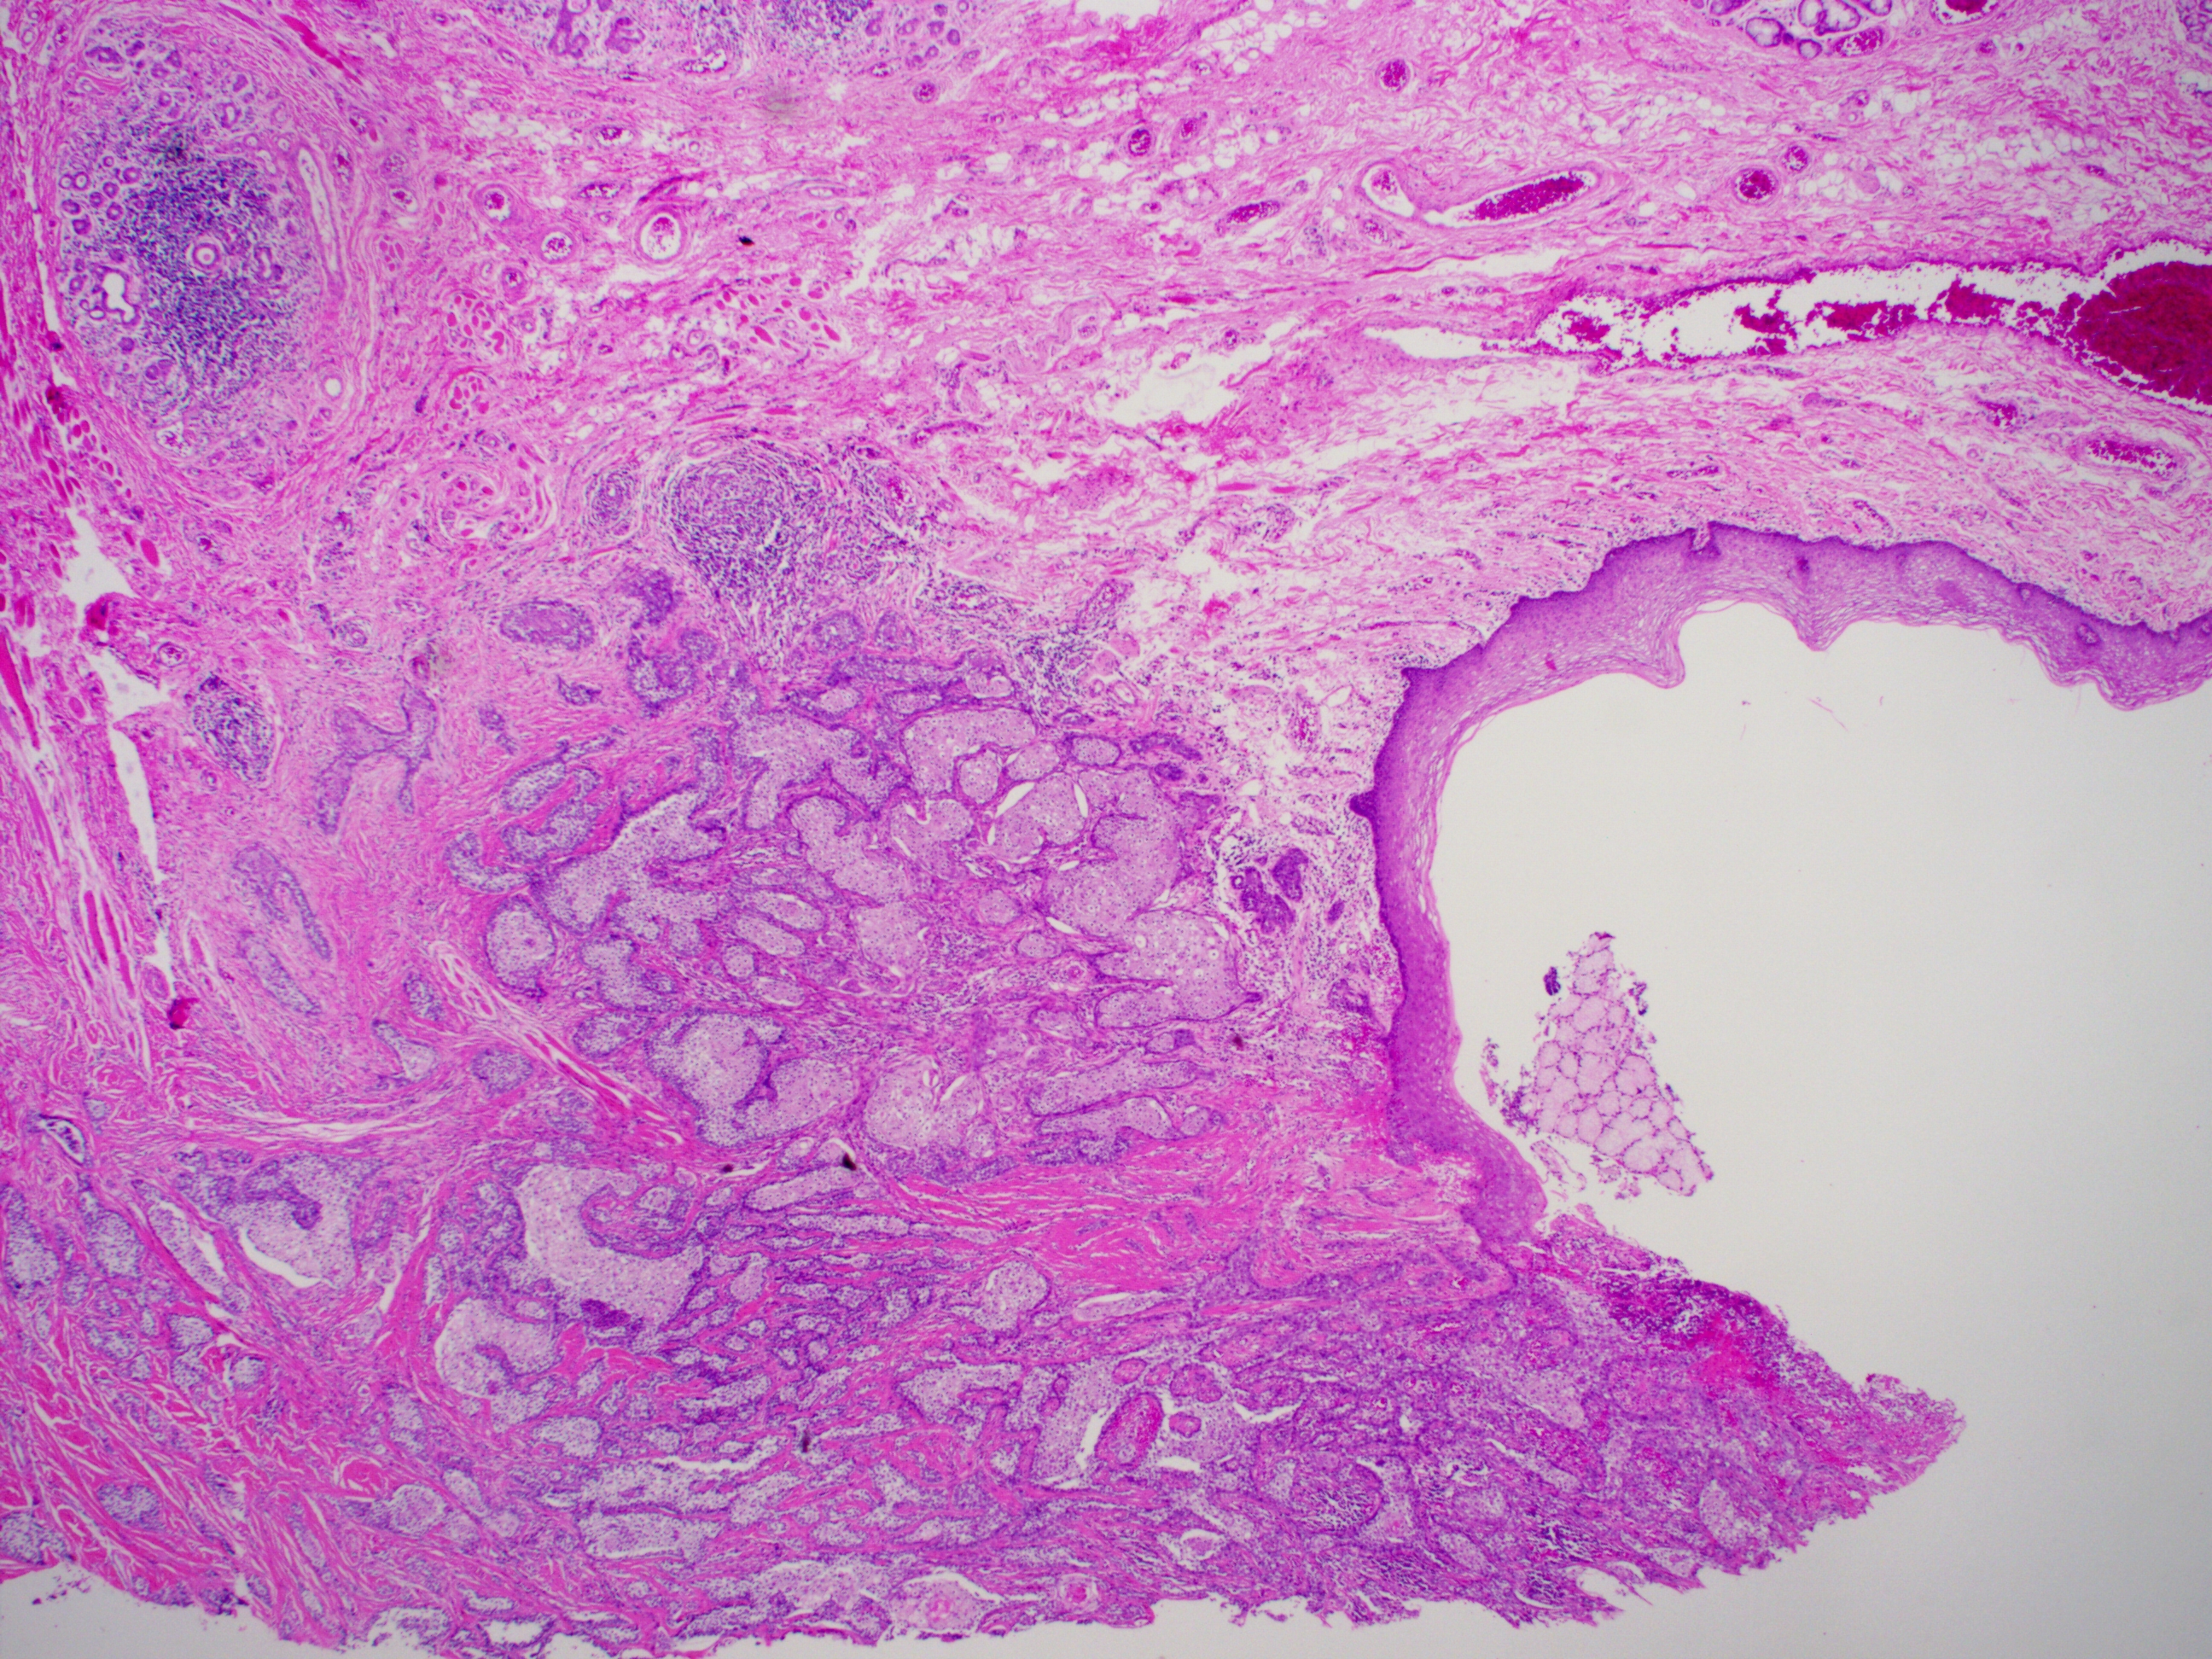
Image 1: H&E stain, 2x objective.
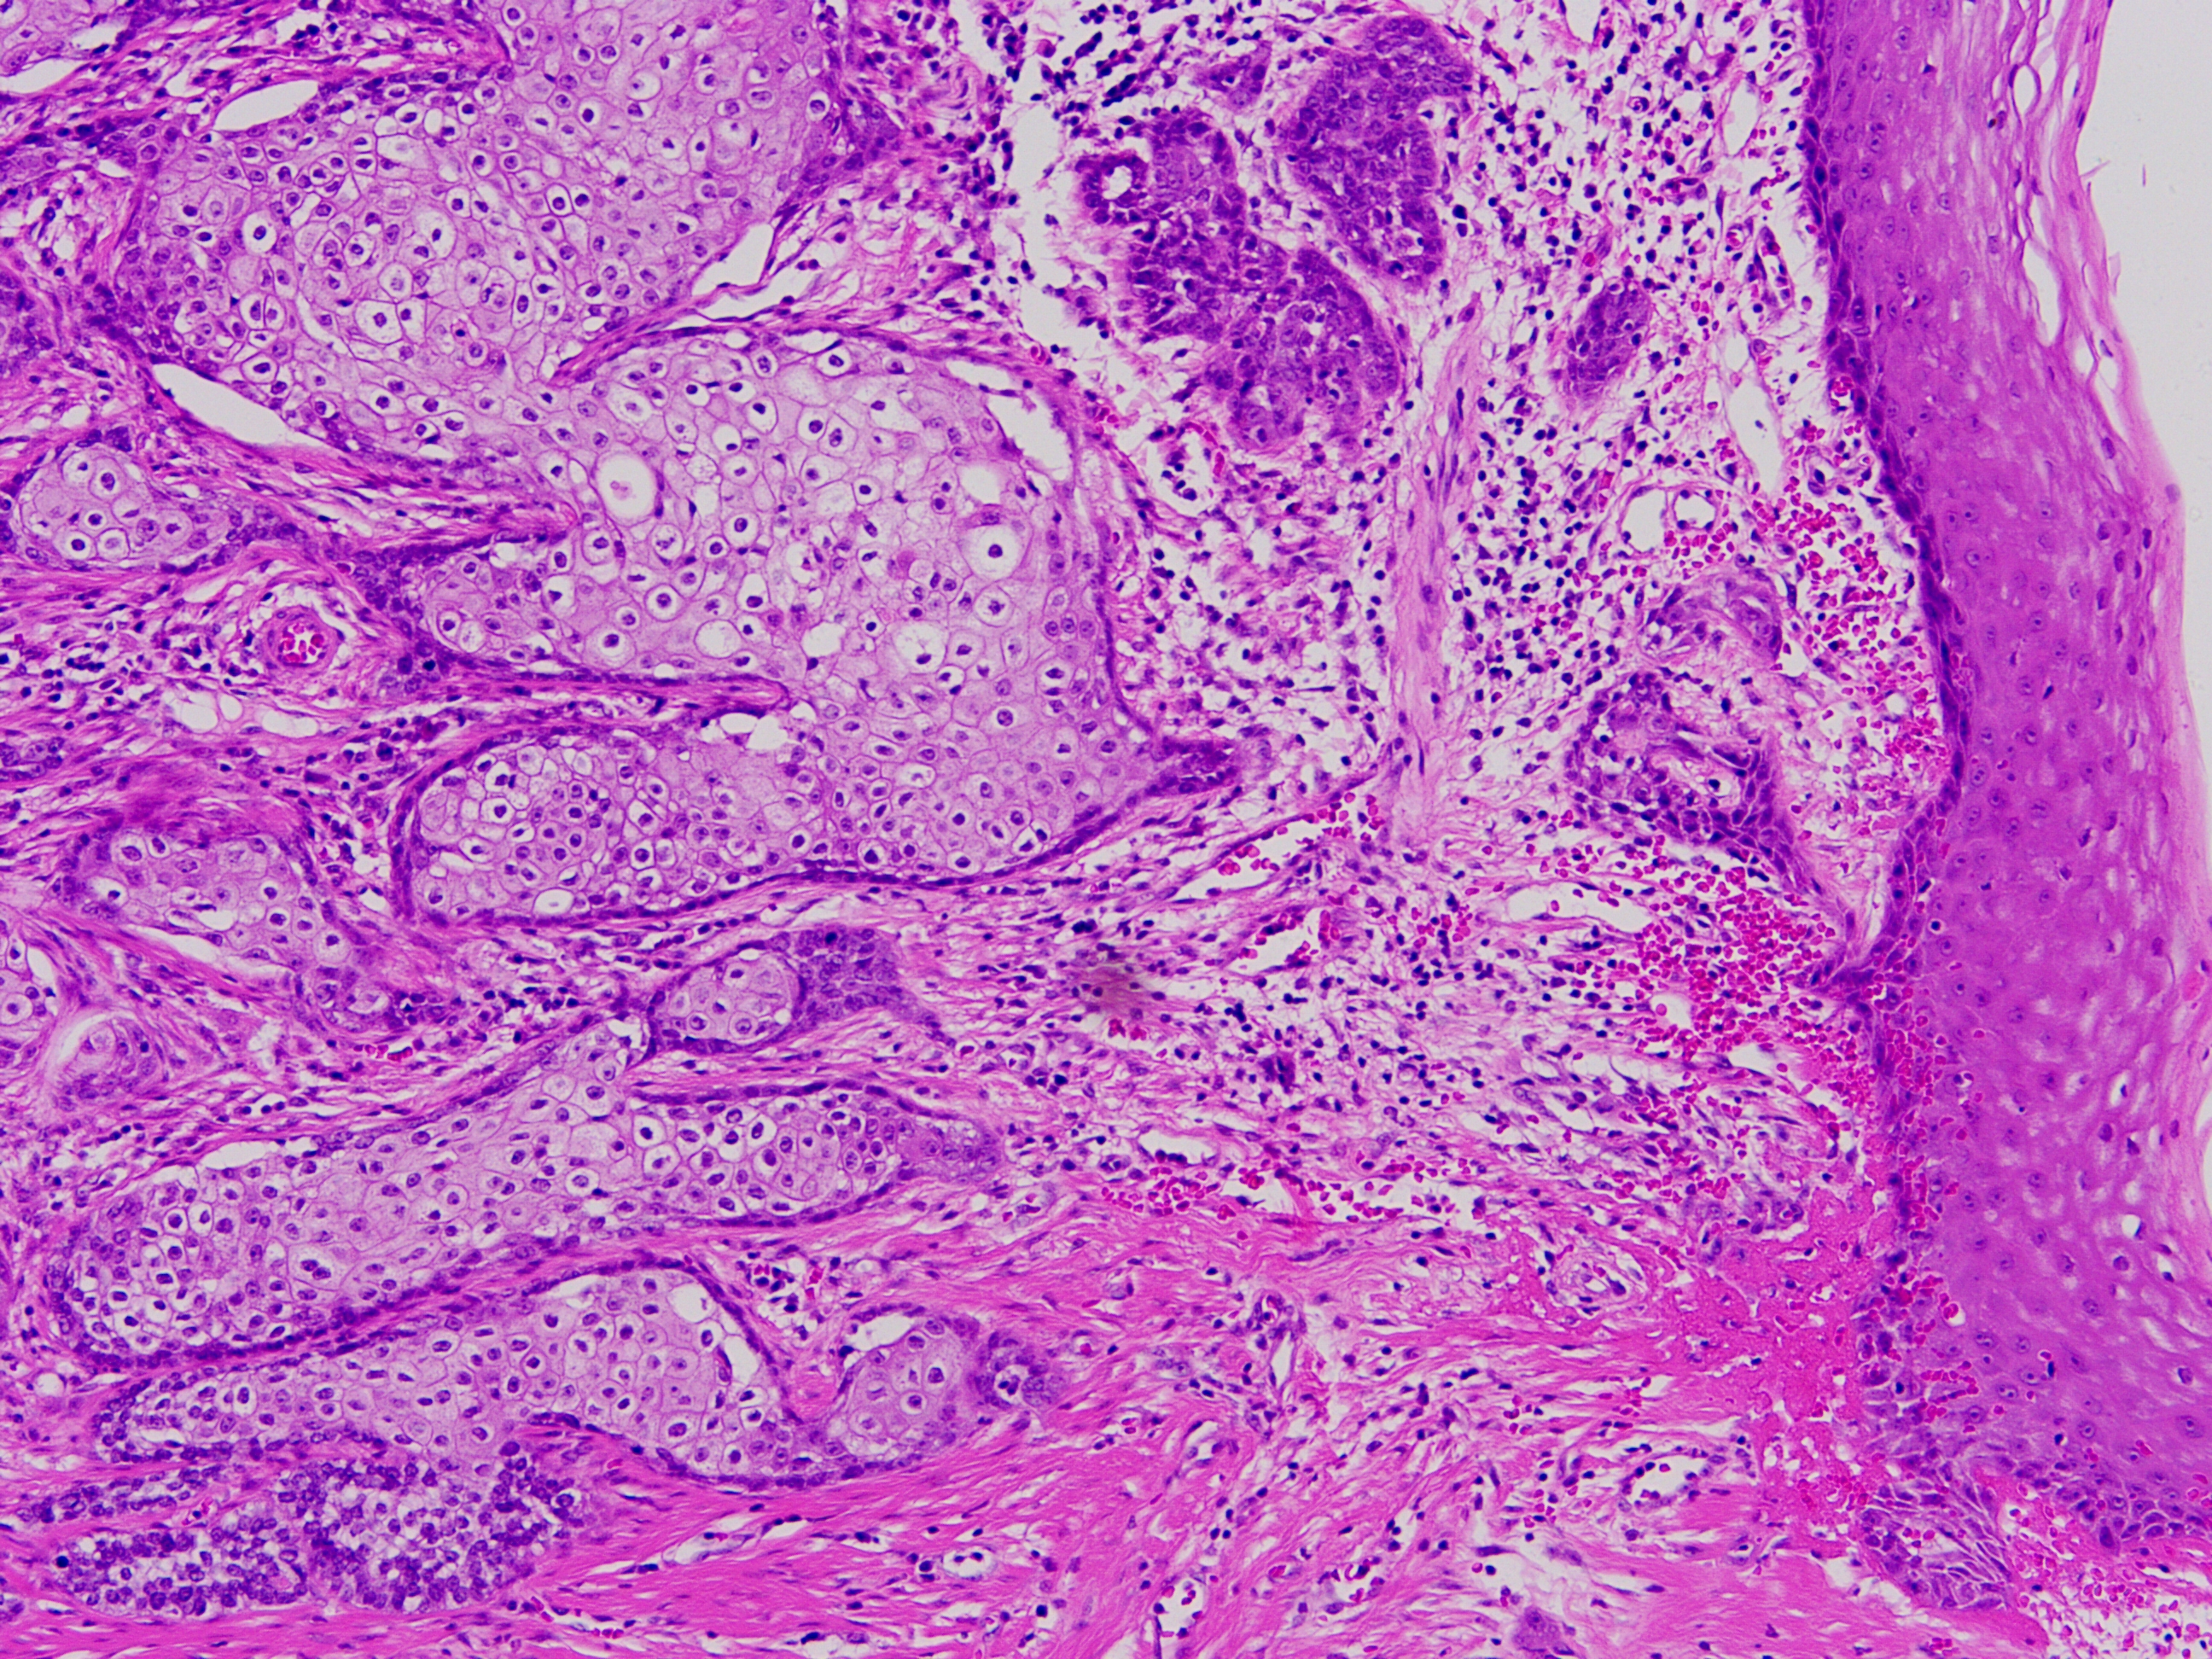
Image 2: H&E stain, 10x objective.
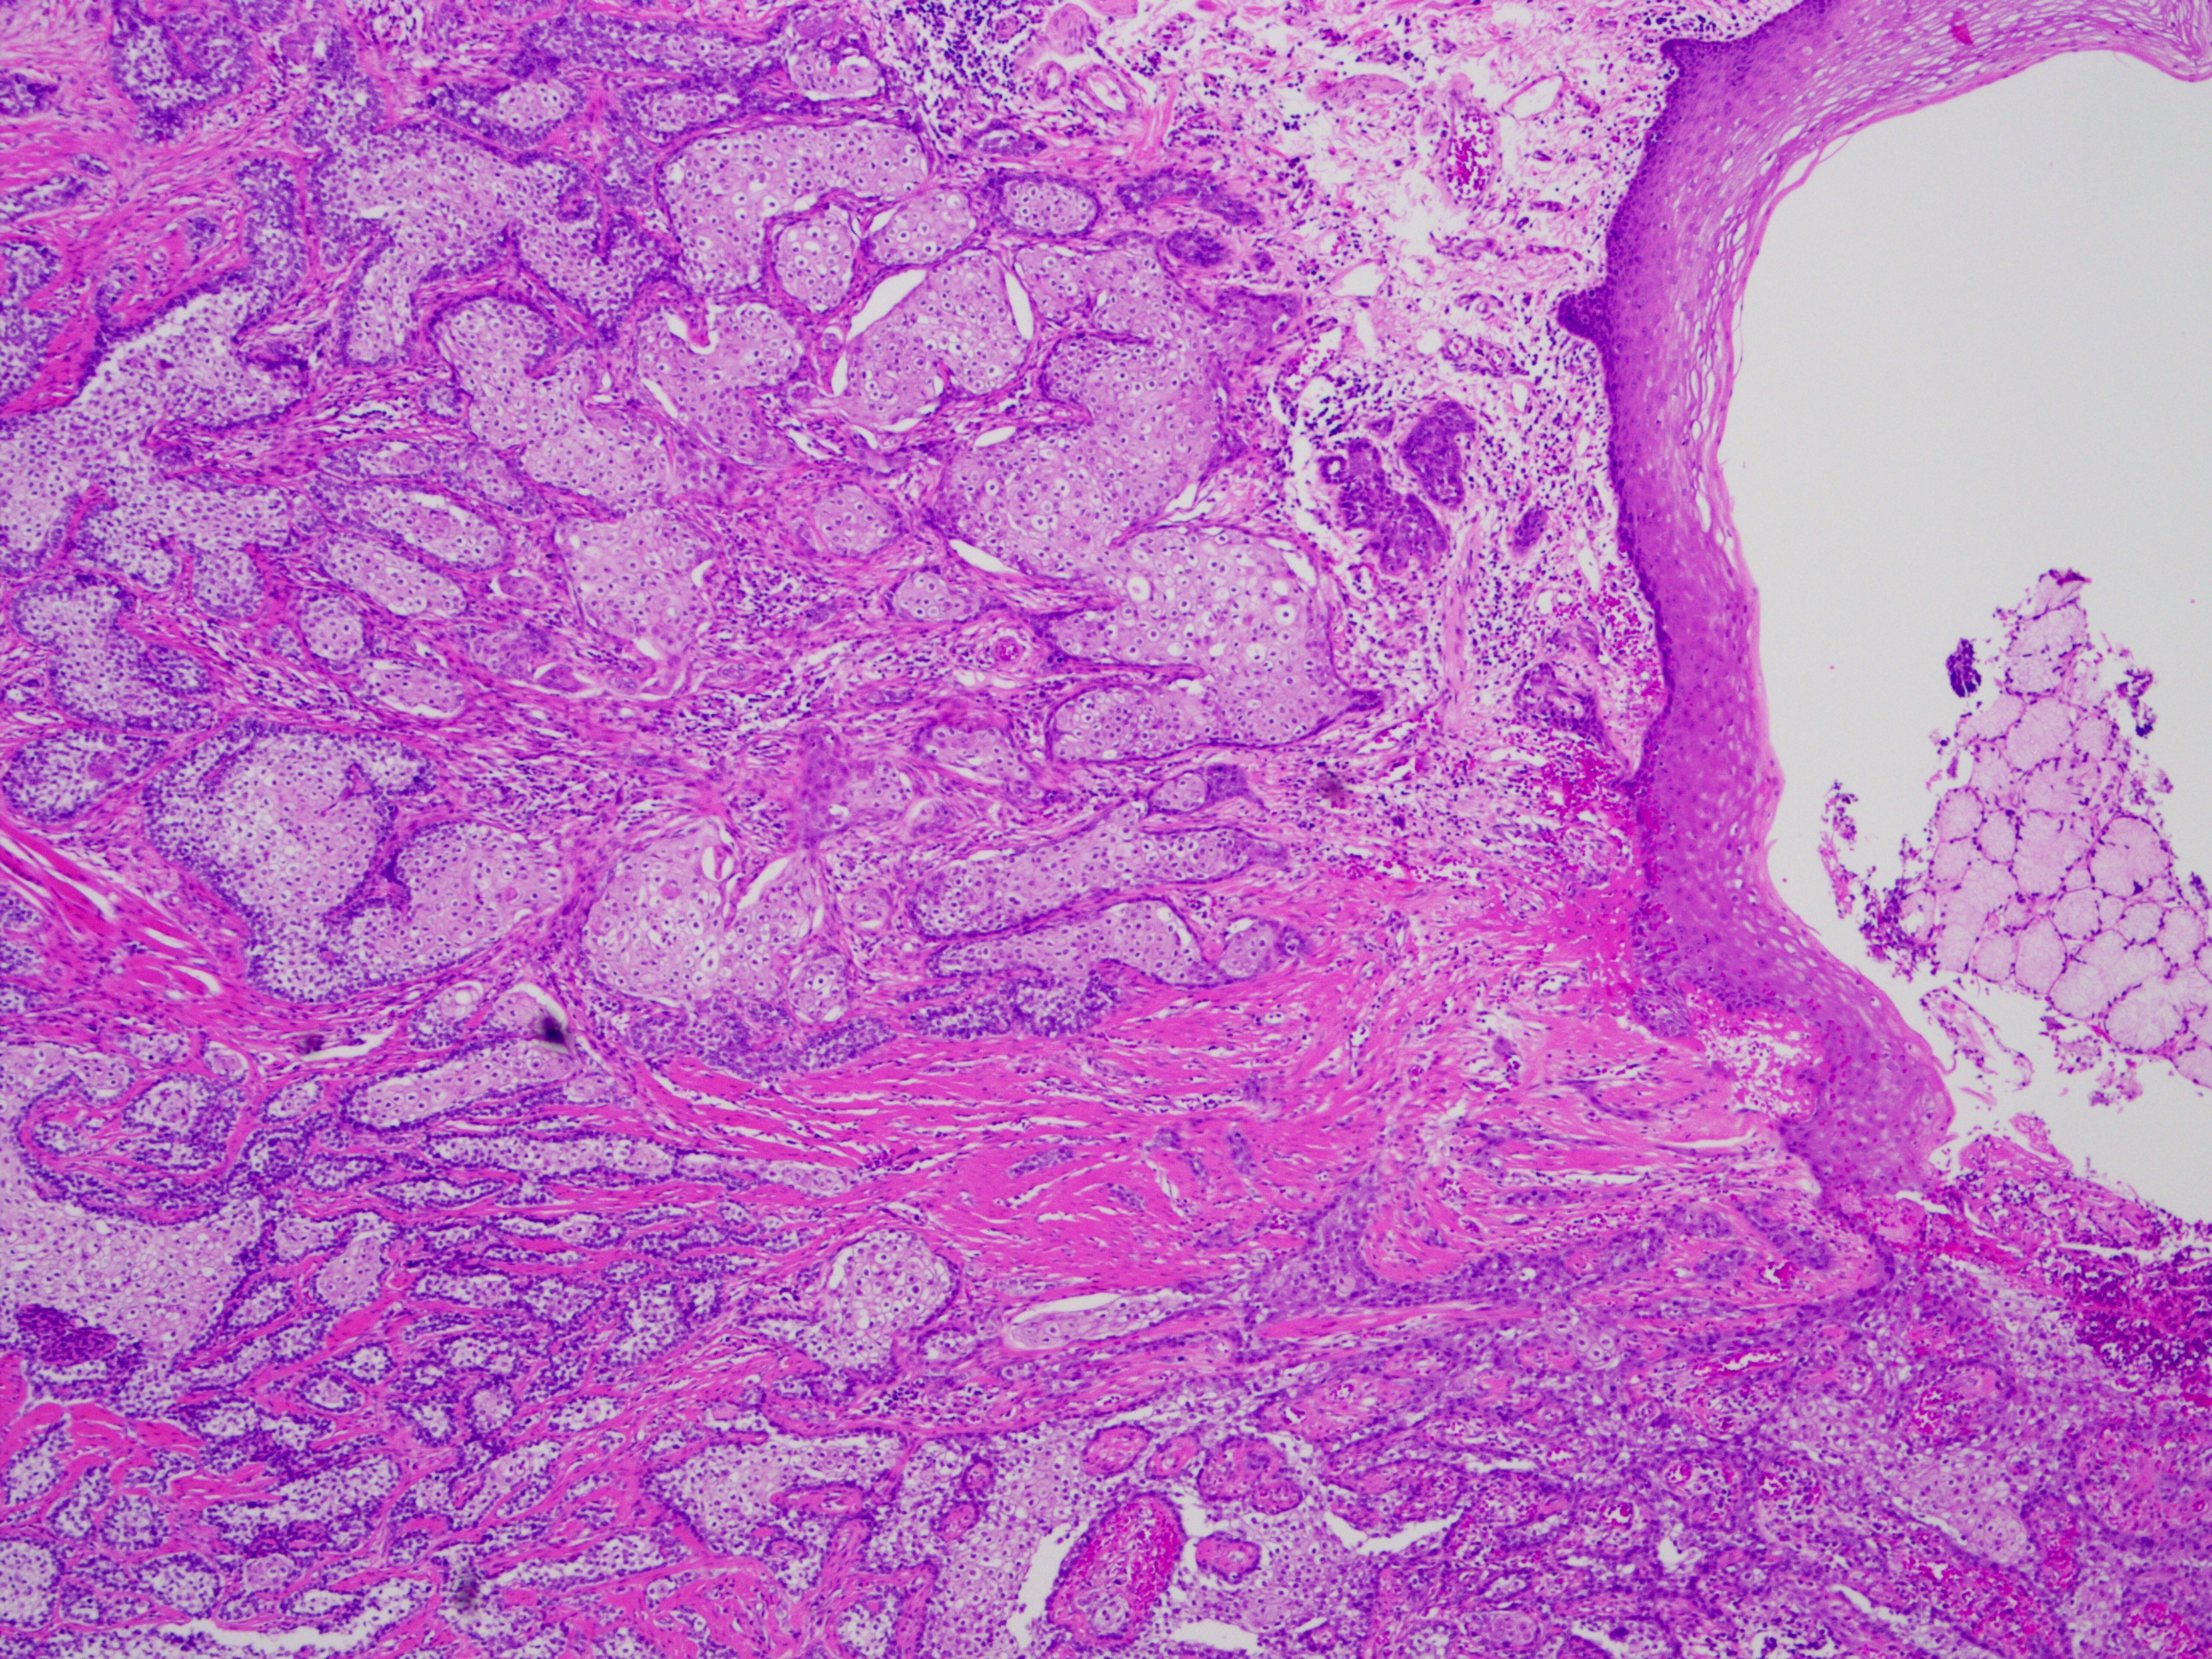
Image 3: H&E stain, 4x objective.
Paraffin section from the gingiva or jaw, H&E: three microscope photos from the tumor.
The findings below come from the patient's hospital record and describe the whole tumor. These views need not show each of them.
The recorded diagnosis is squamous cell carcinoma (SCC), moderately differentiated. The patient's record lists perineural invasion (PNI). No evidence of vascular invasion or metastasis to head and neck lymph nodes is recorded. The record gives the surgical margin as clear of tumor.